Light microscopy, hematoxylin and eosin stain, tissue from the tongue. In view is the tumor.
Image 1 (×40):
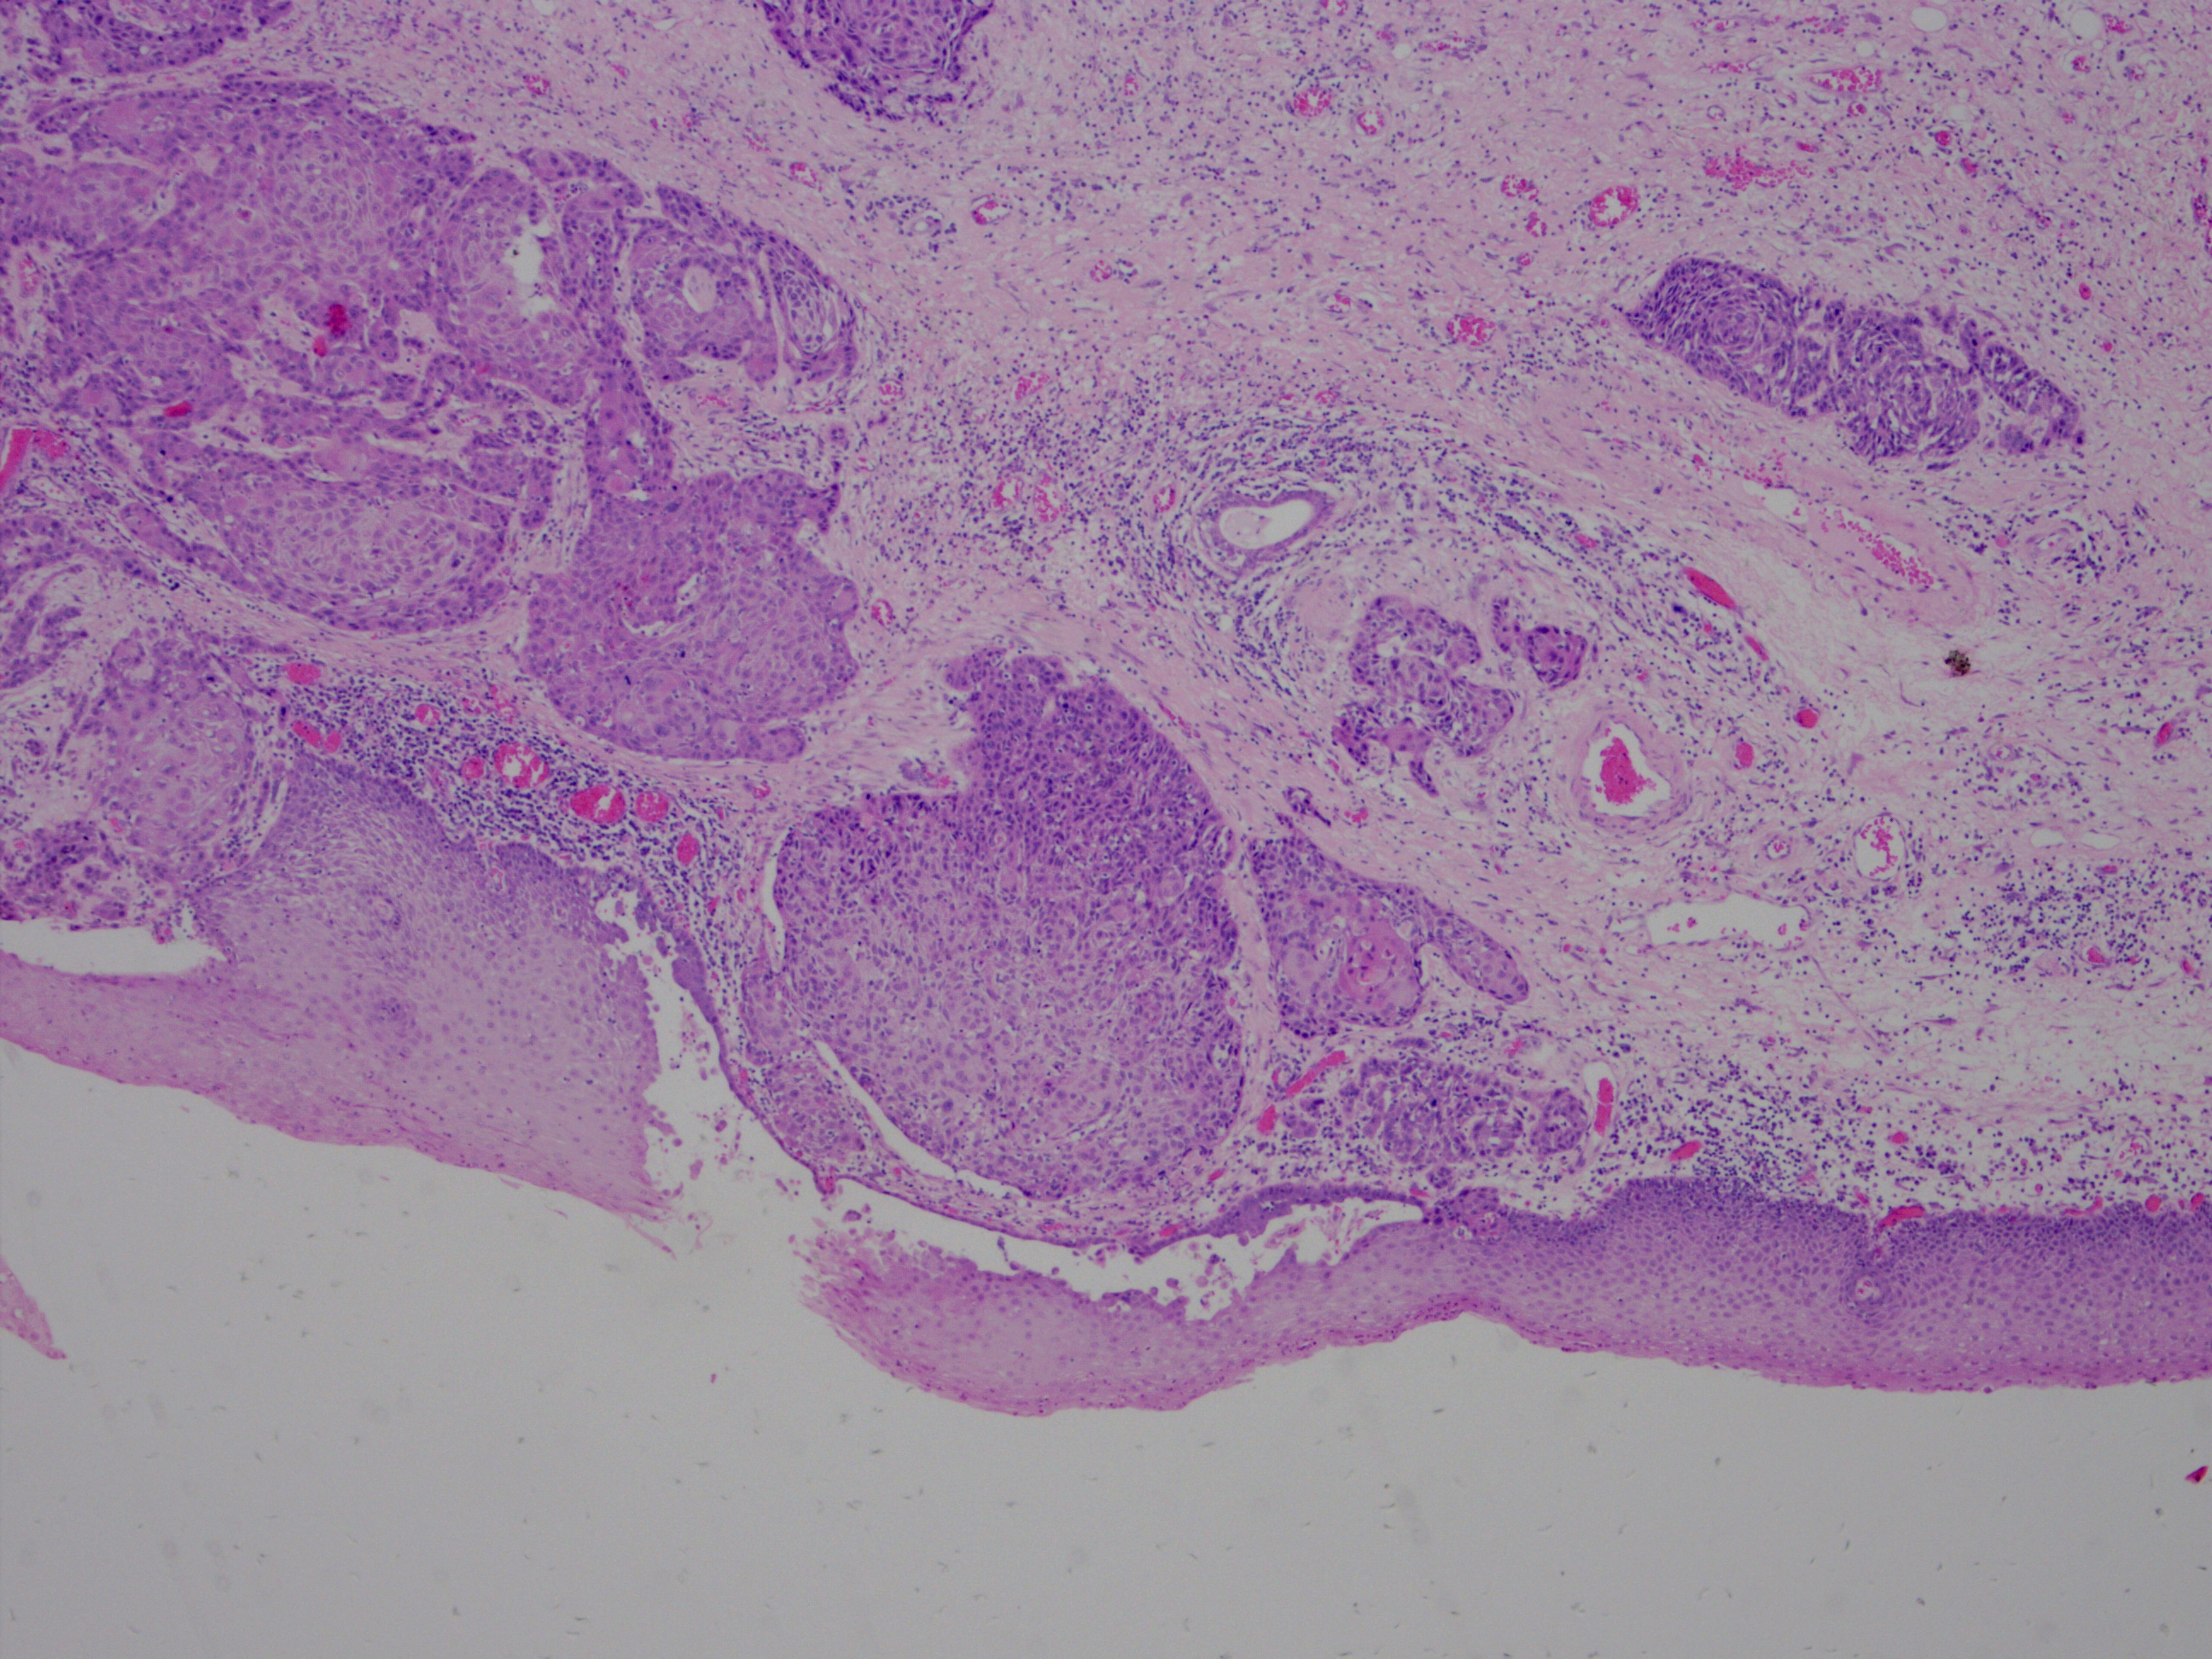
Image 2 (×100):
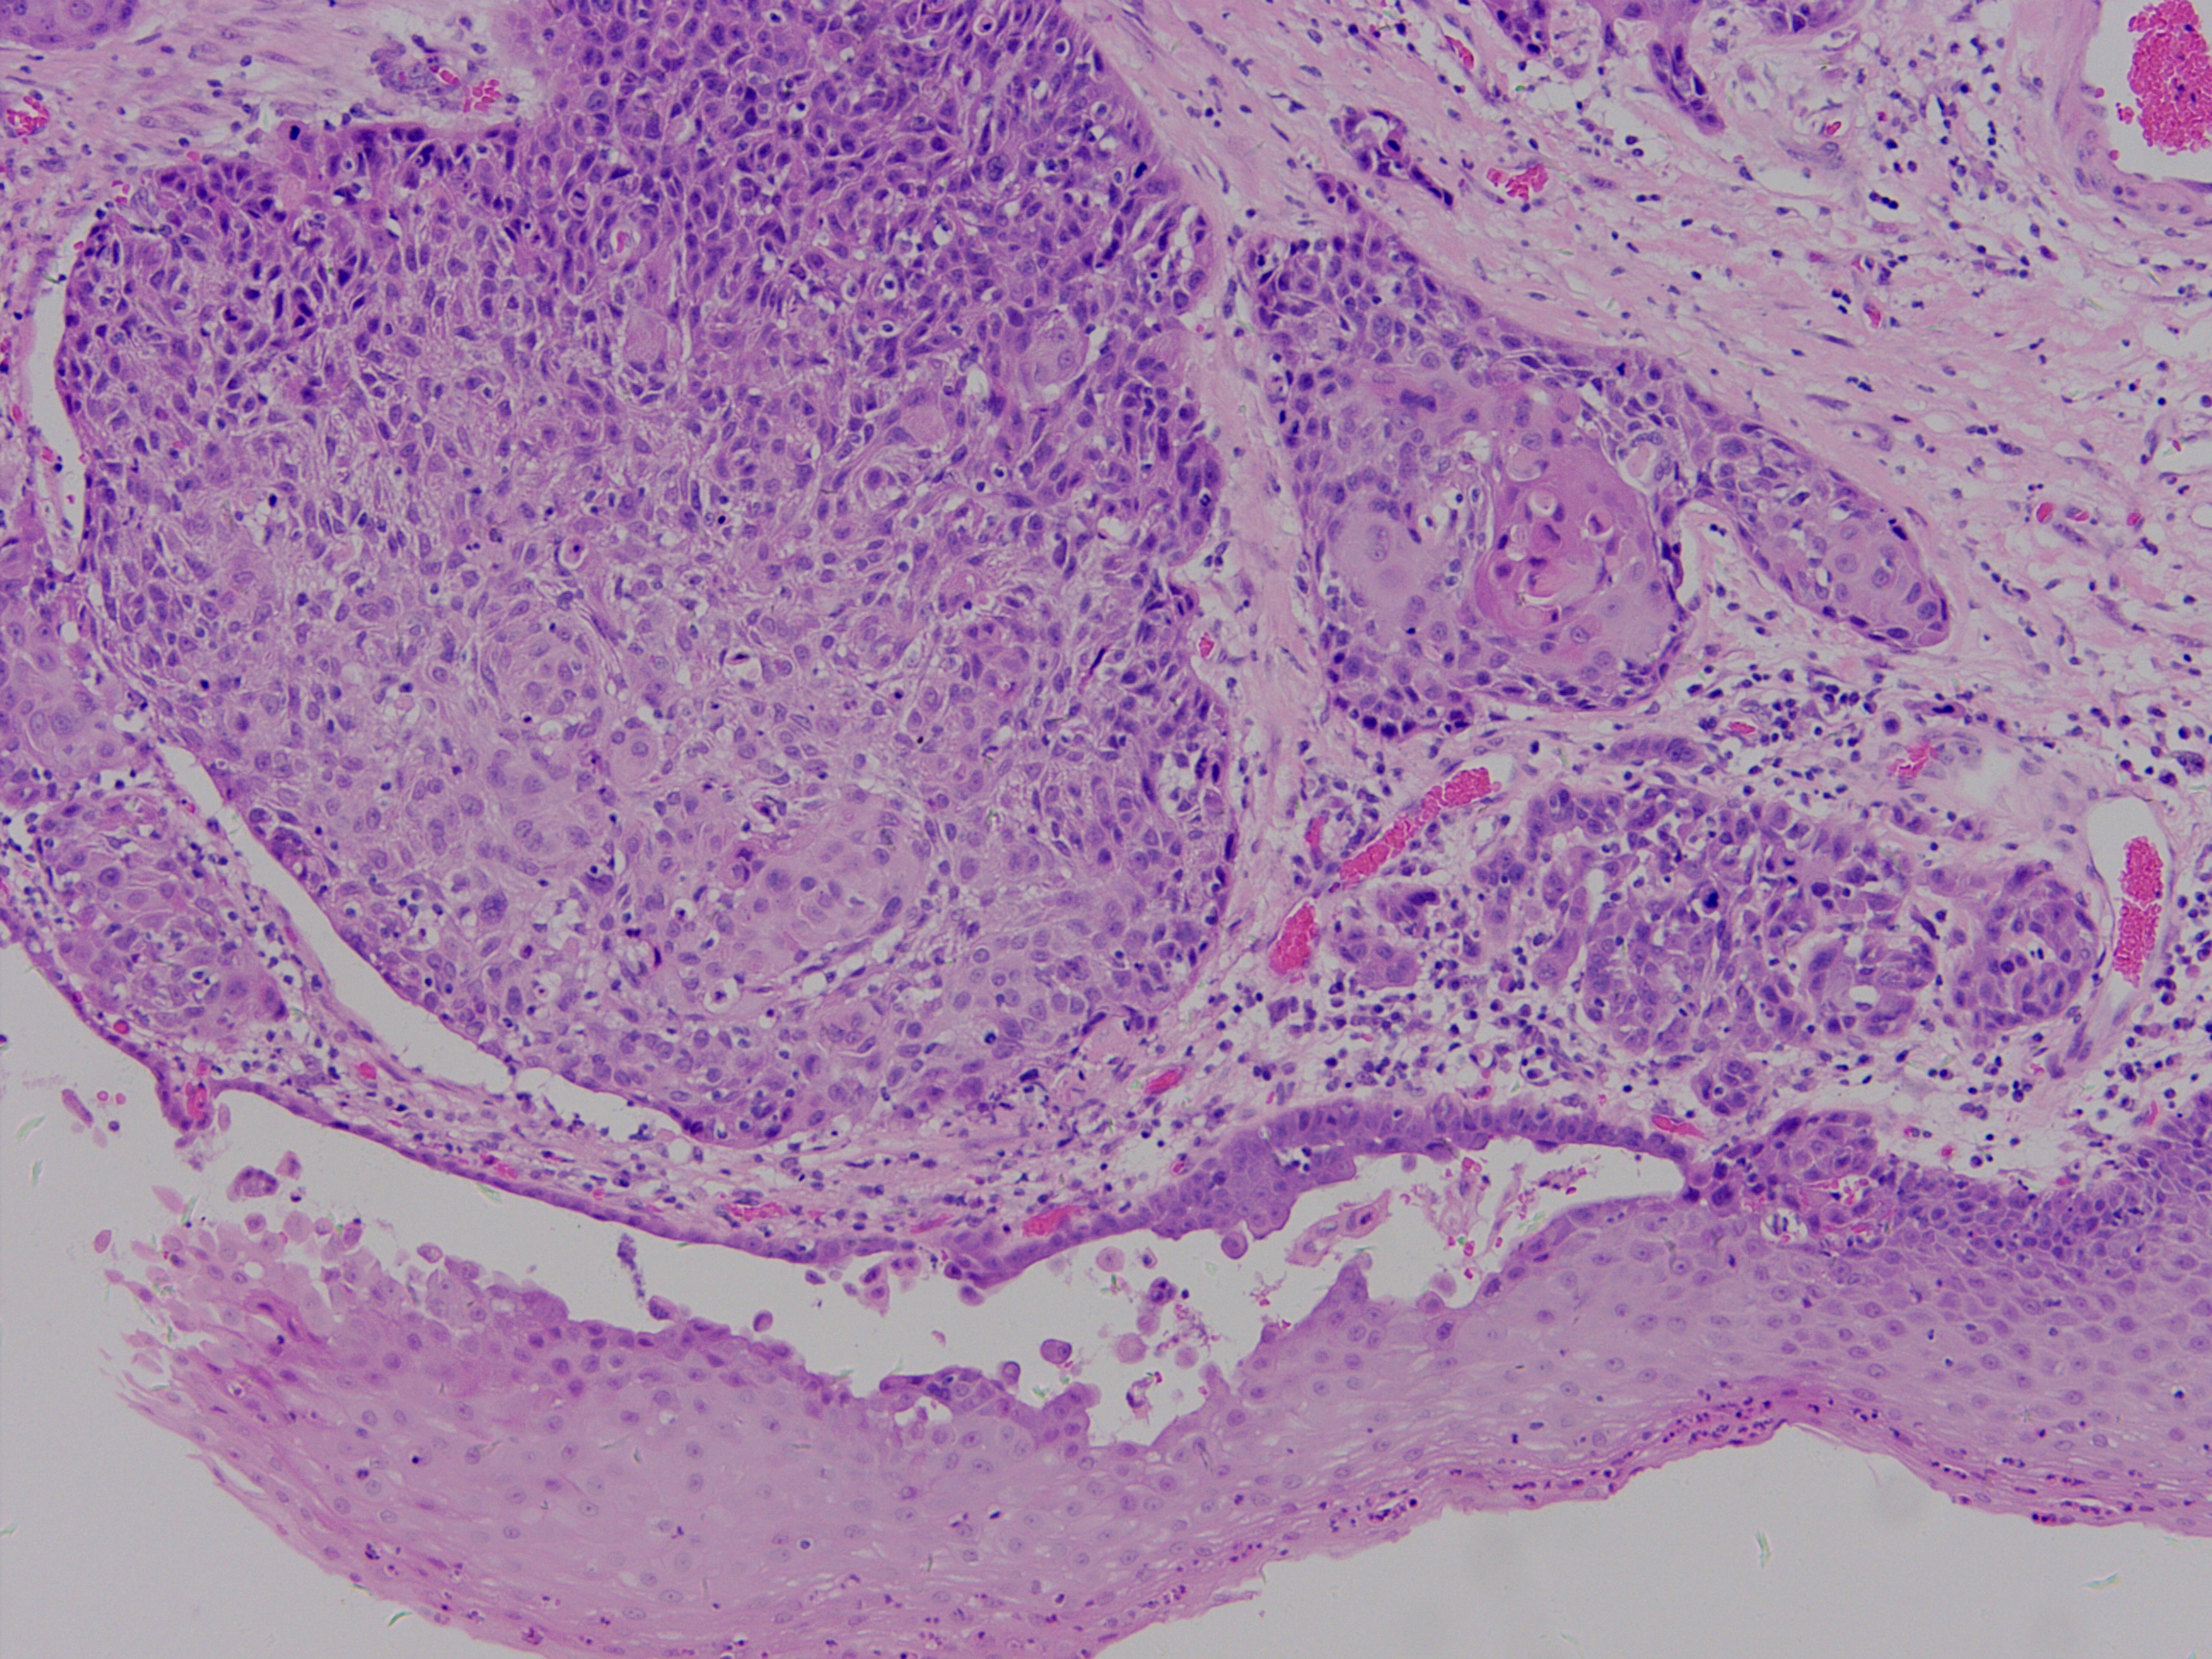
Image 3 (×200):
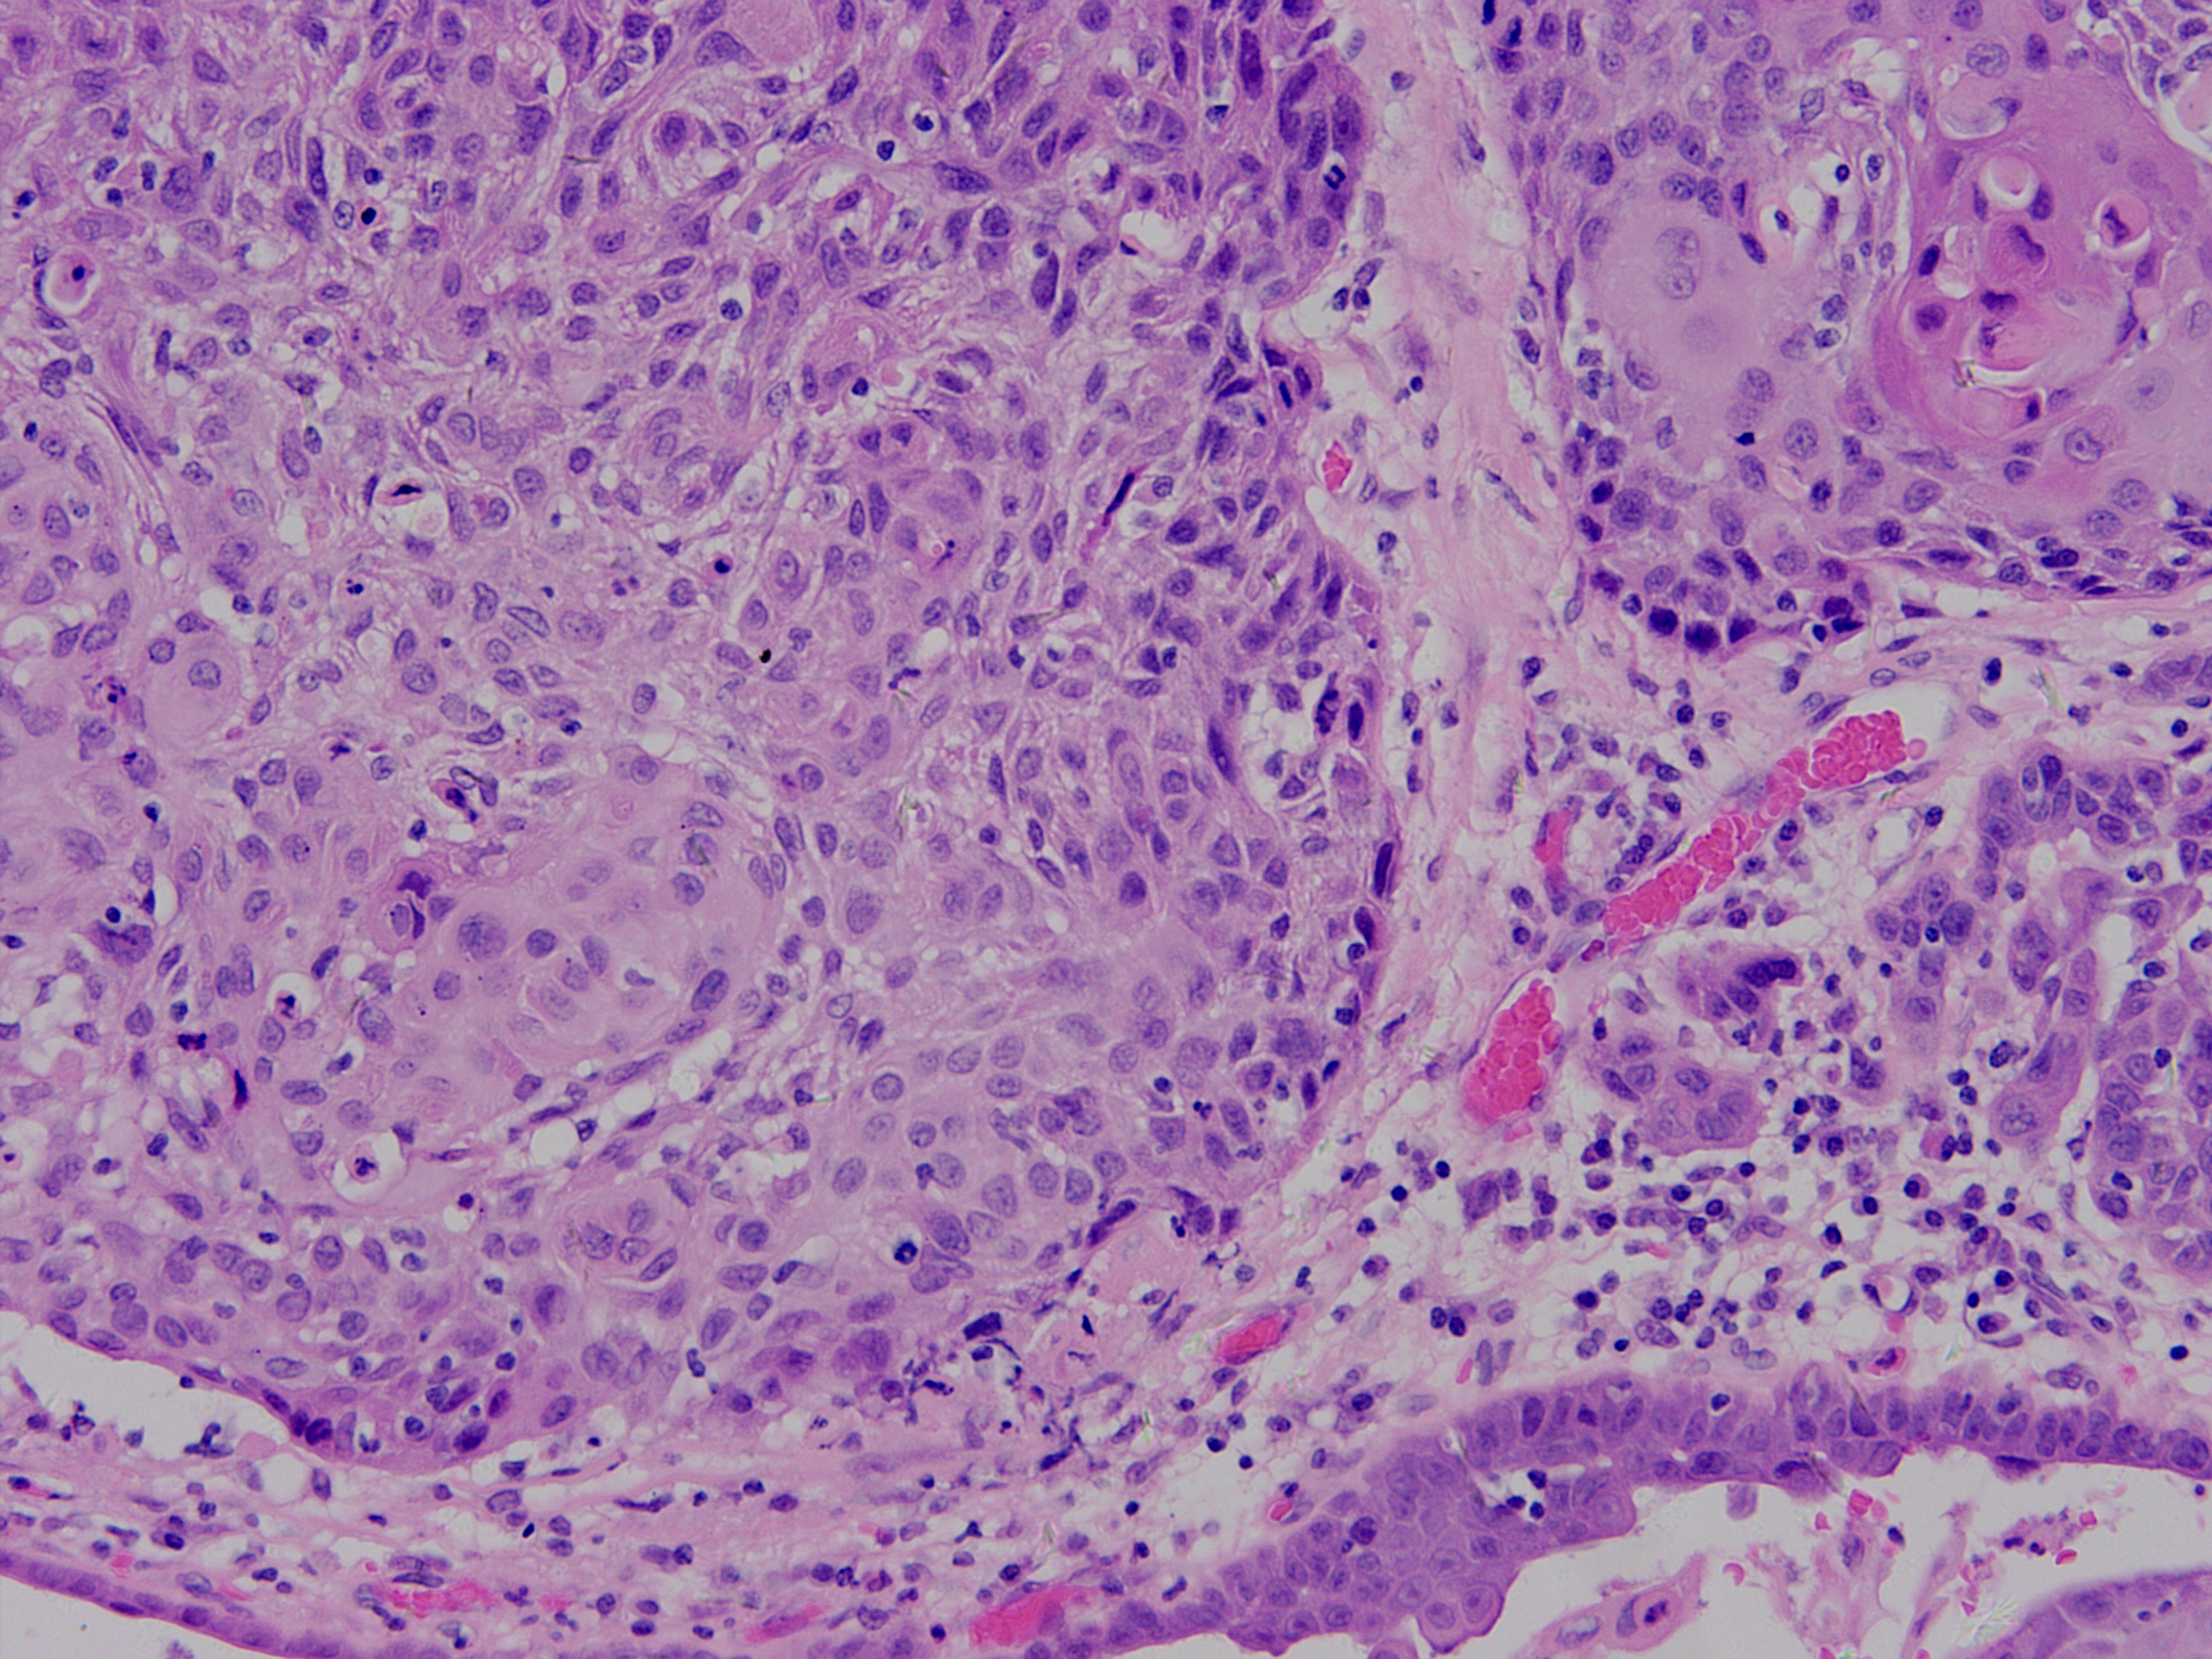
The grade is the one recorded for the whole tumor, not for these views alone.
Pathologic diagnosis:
Moderately differentiated squamous cell carcinoma (G2).